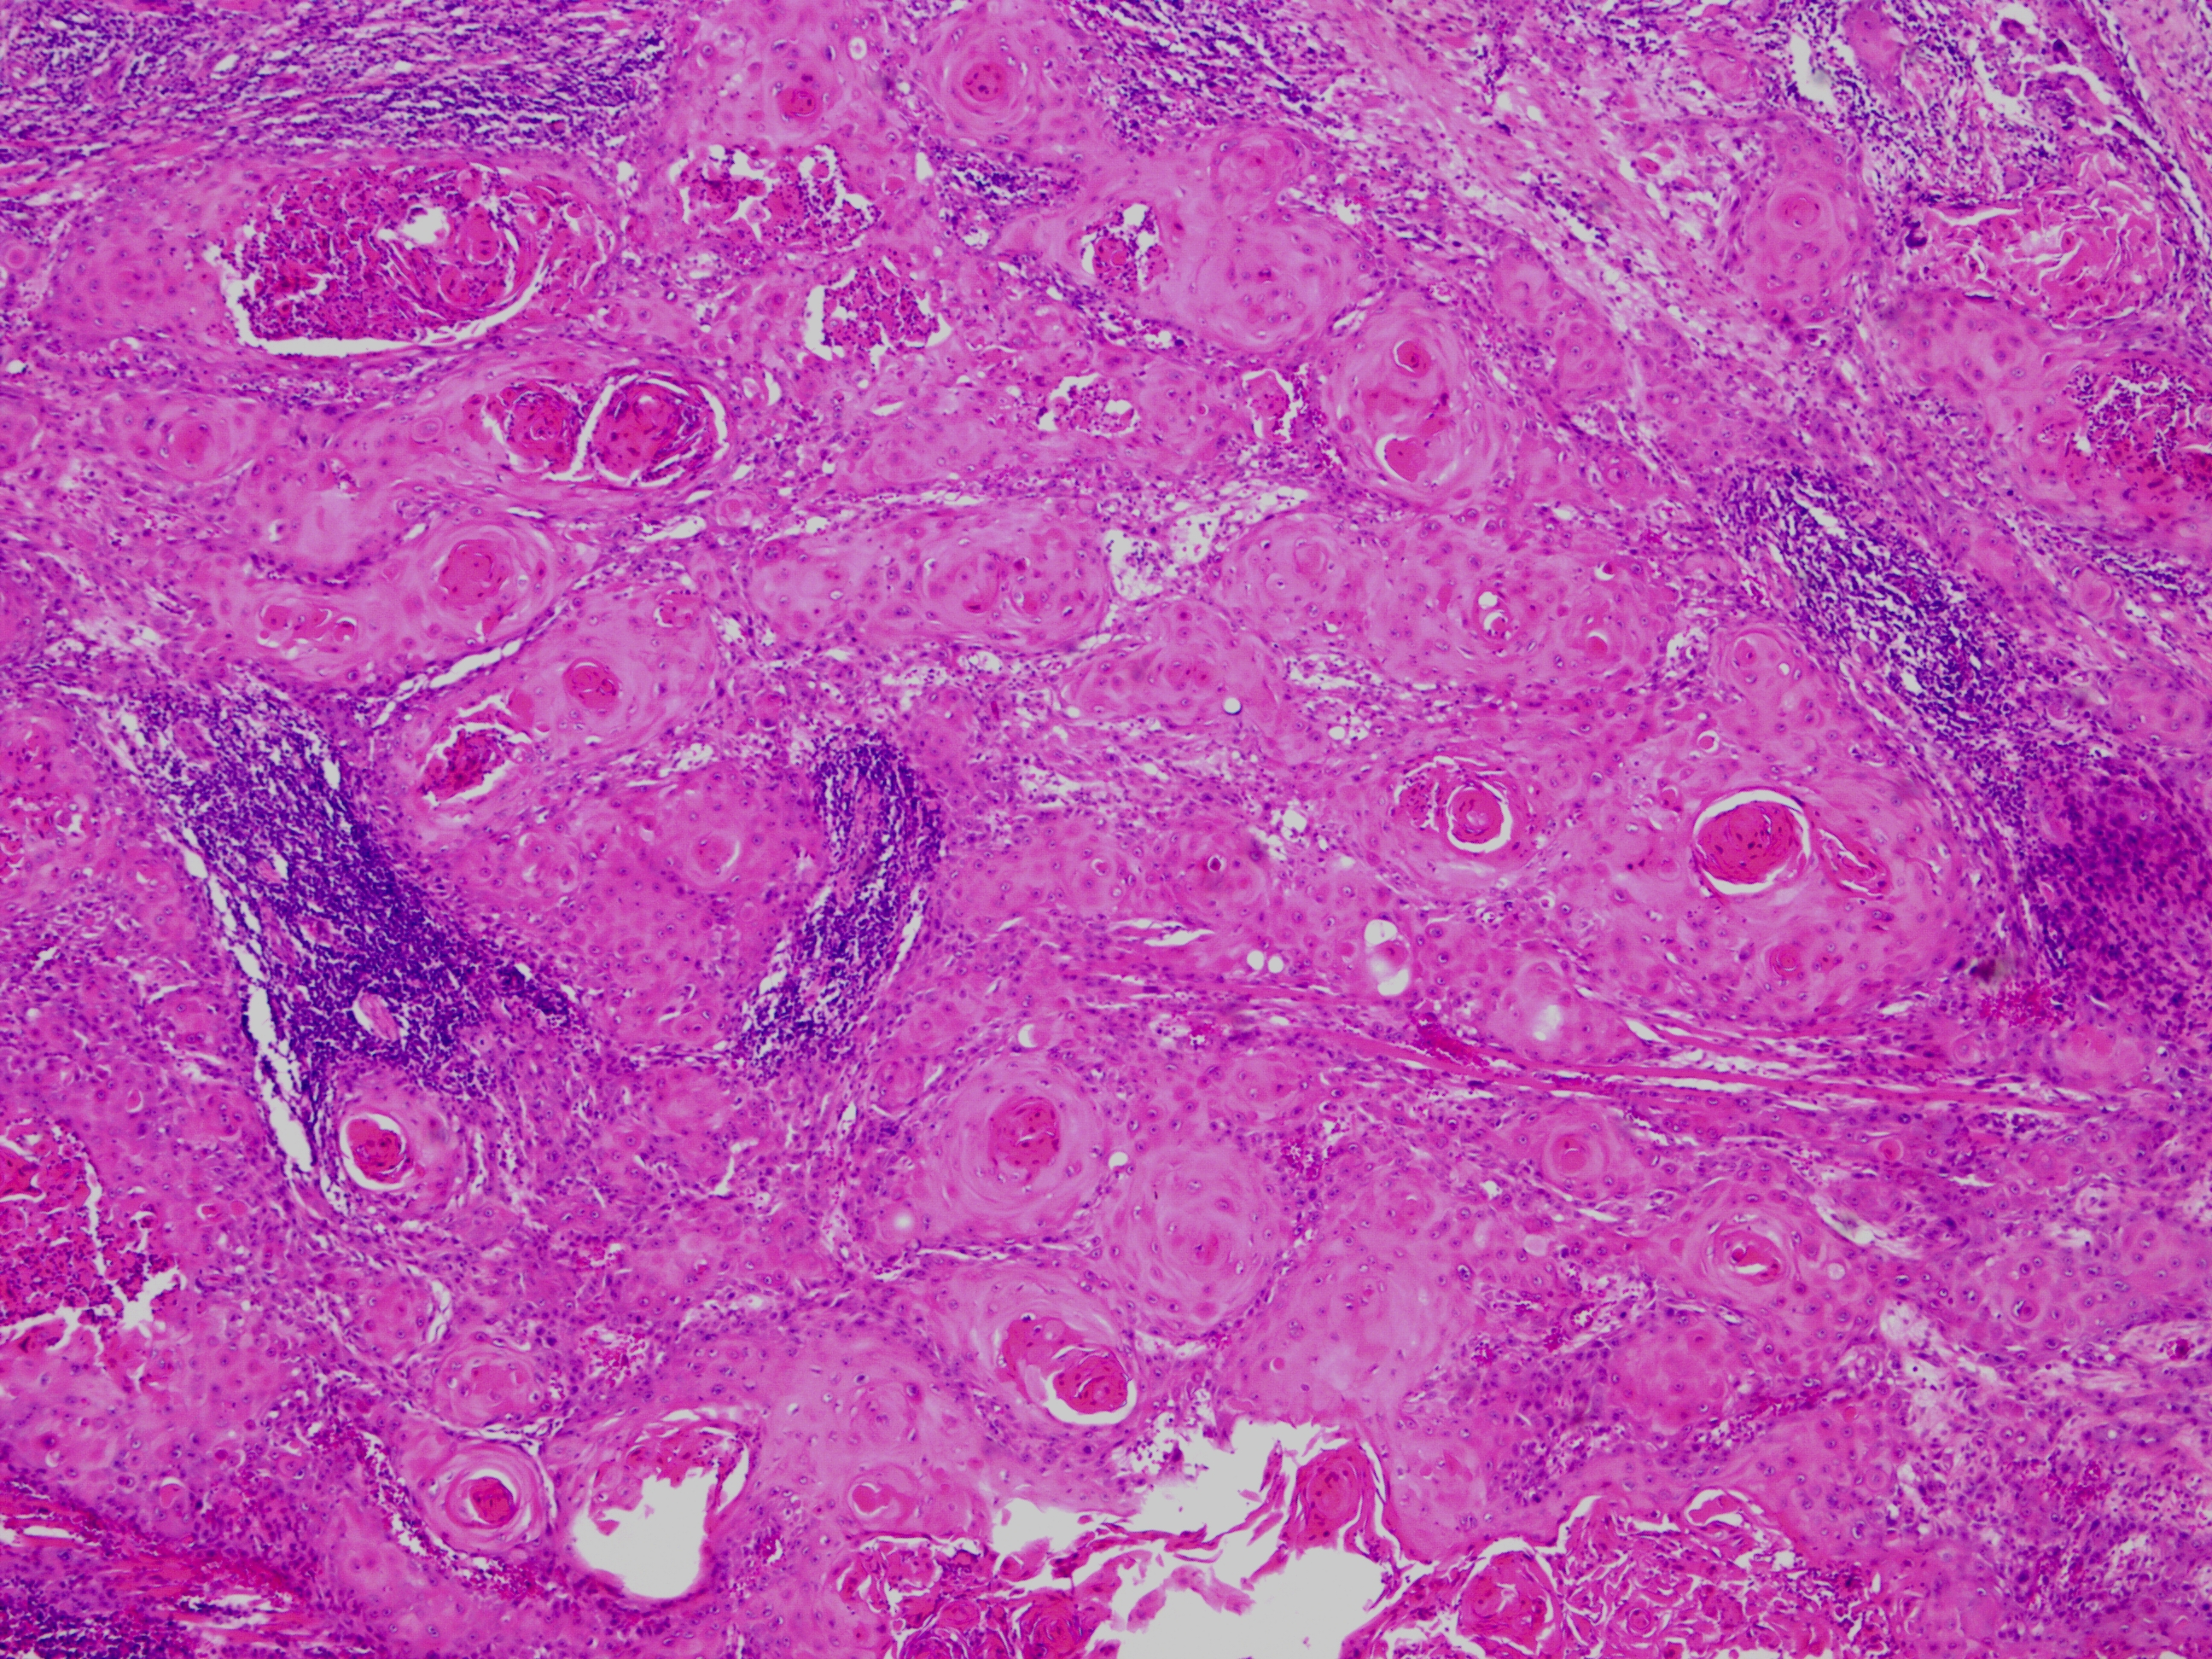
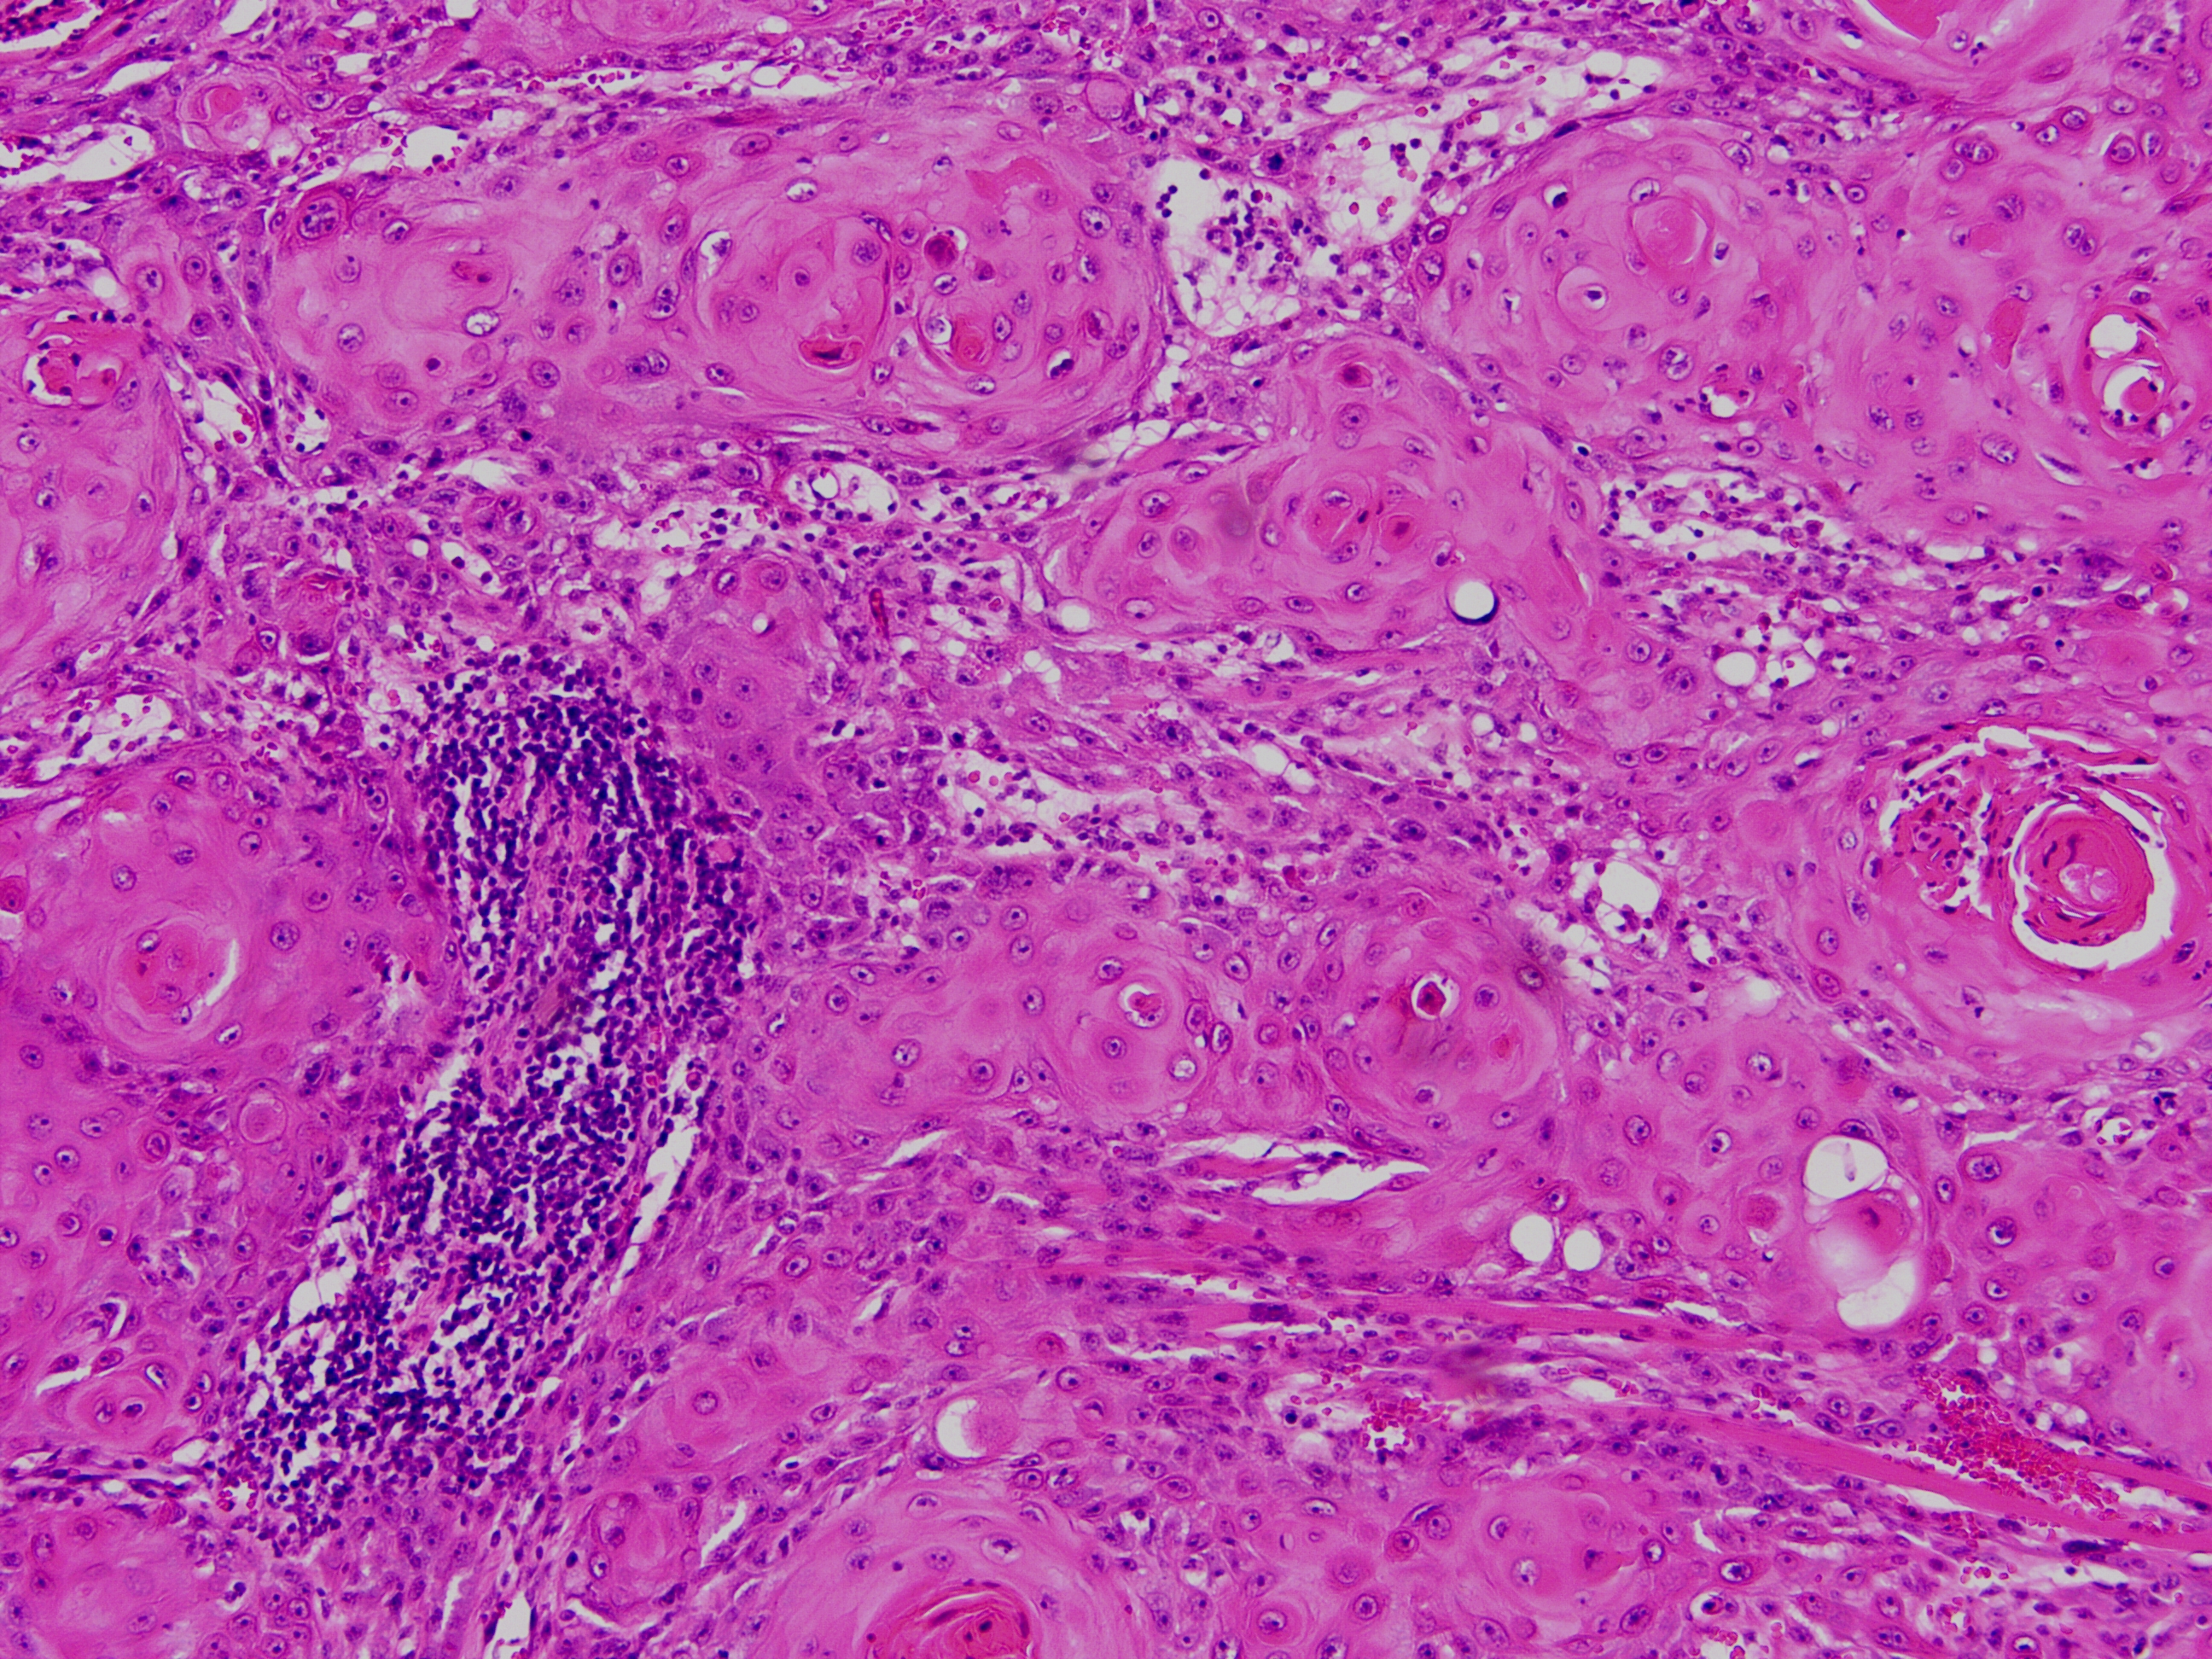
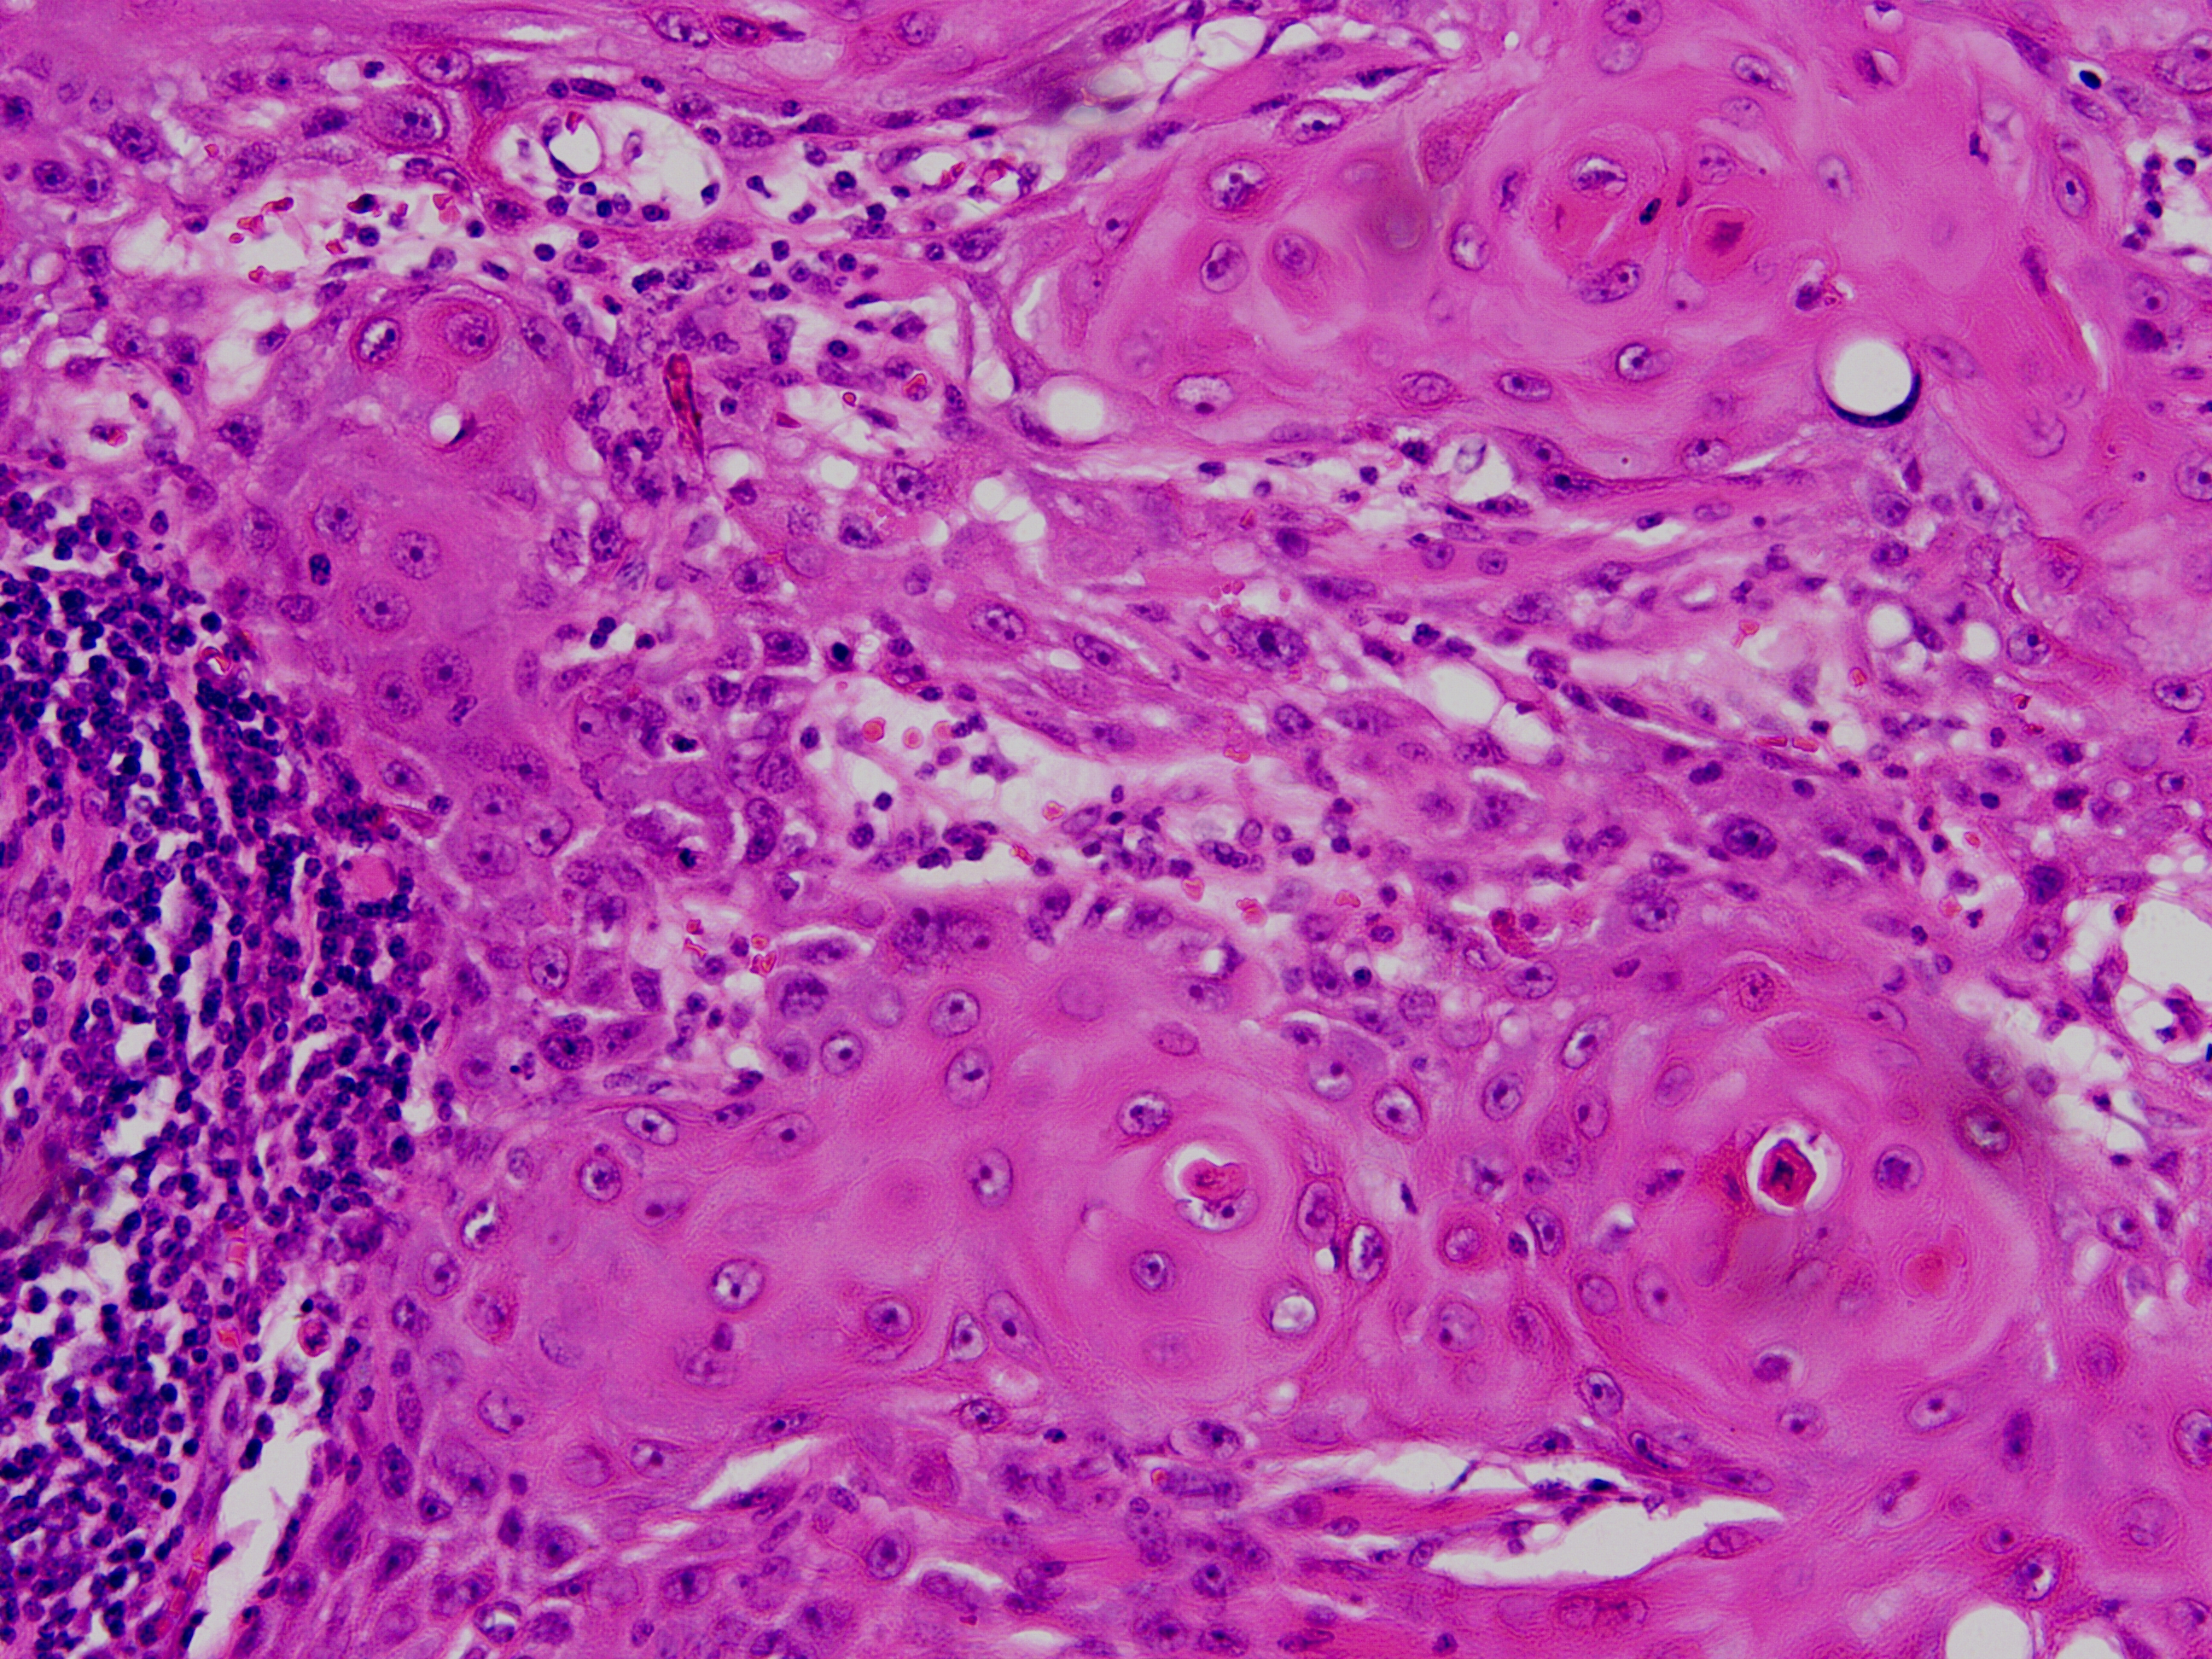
Formalin-fixed, paraffin-embedded tissue from the buccal mucosa, stained with H&E; three microscope photos from the tumor core at ×40, ×100 and ×200, in that order.
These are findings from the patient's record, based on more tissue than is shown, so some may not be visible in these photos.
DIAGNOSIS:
Squamous cell carcinoma (SCC), well differentiated.
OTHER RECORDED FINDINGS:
There is no record of perineural invasion, vascular invasion or lymph node metastasis. The surgical margin was recorded as clear of tumor.